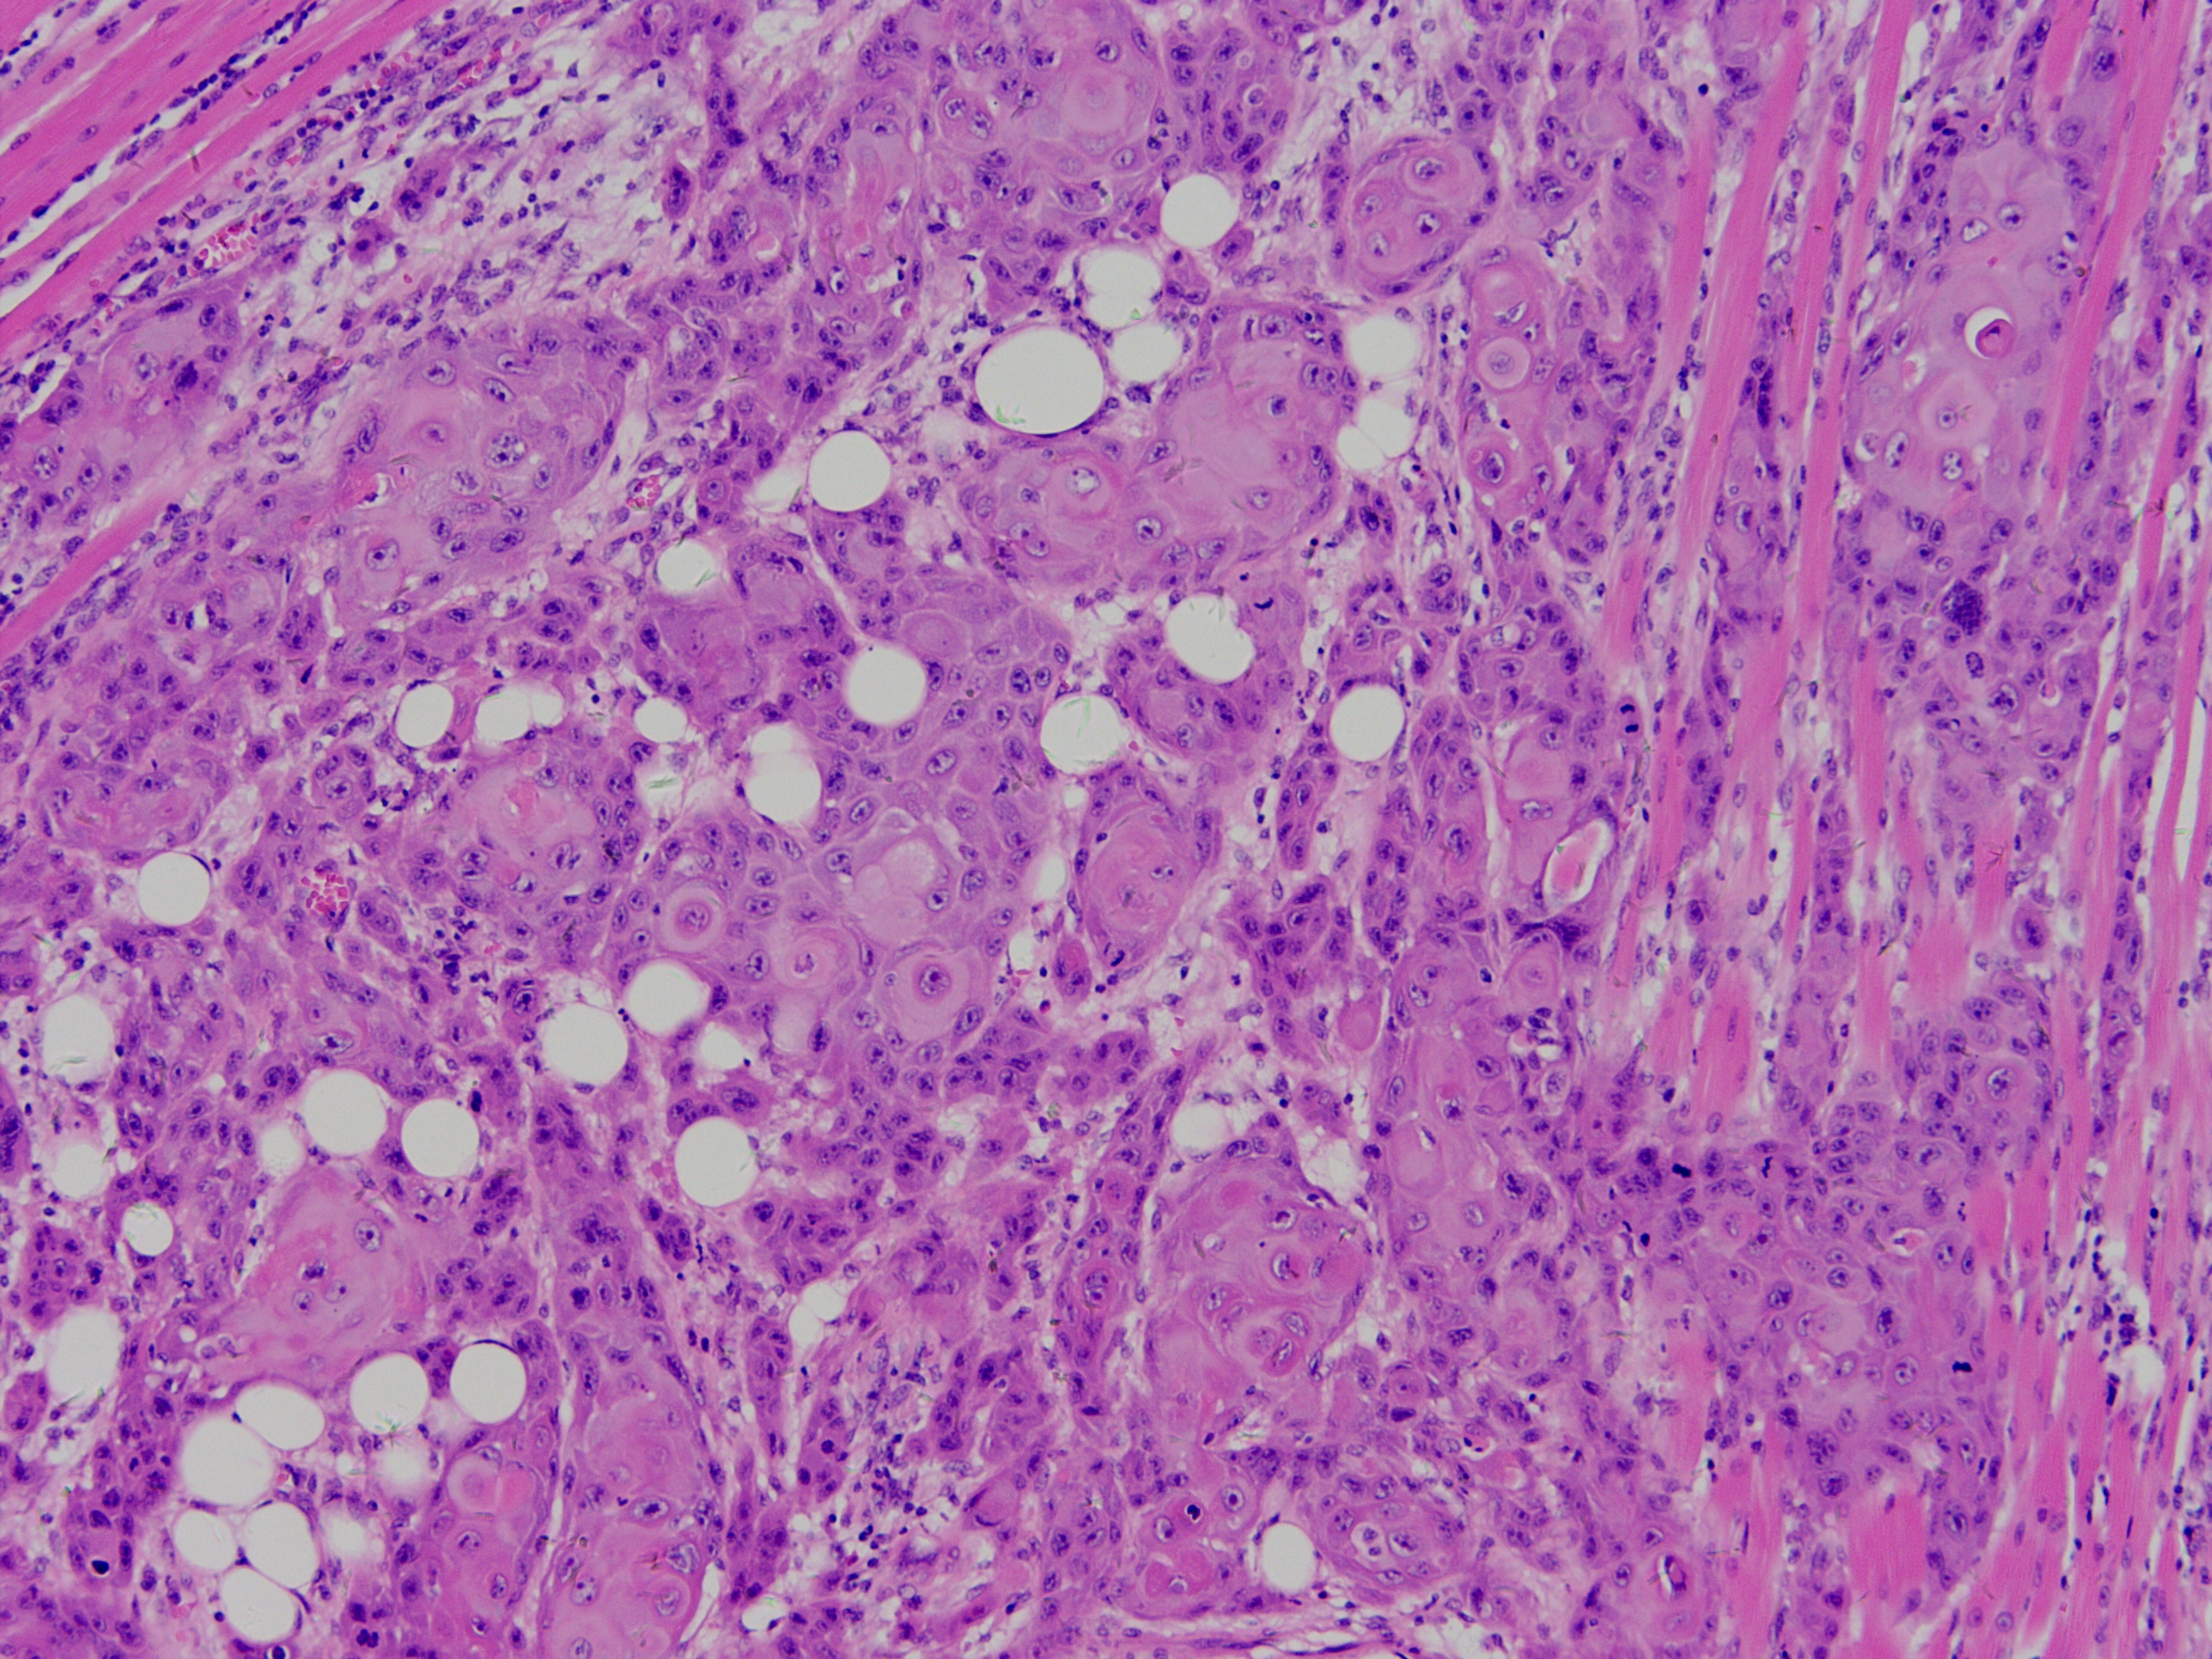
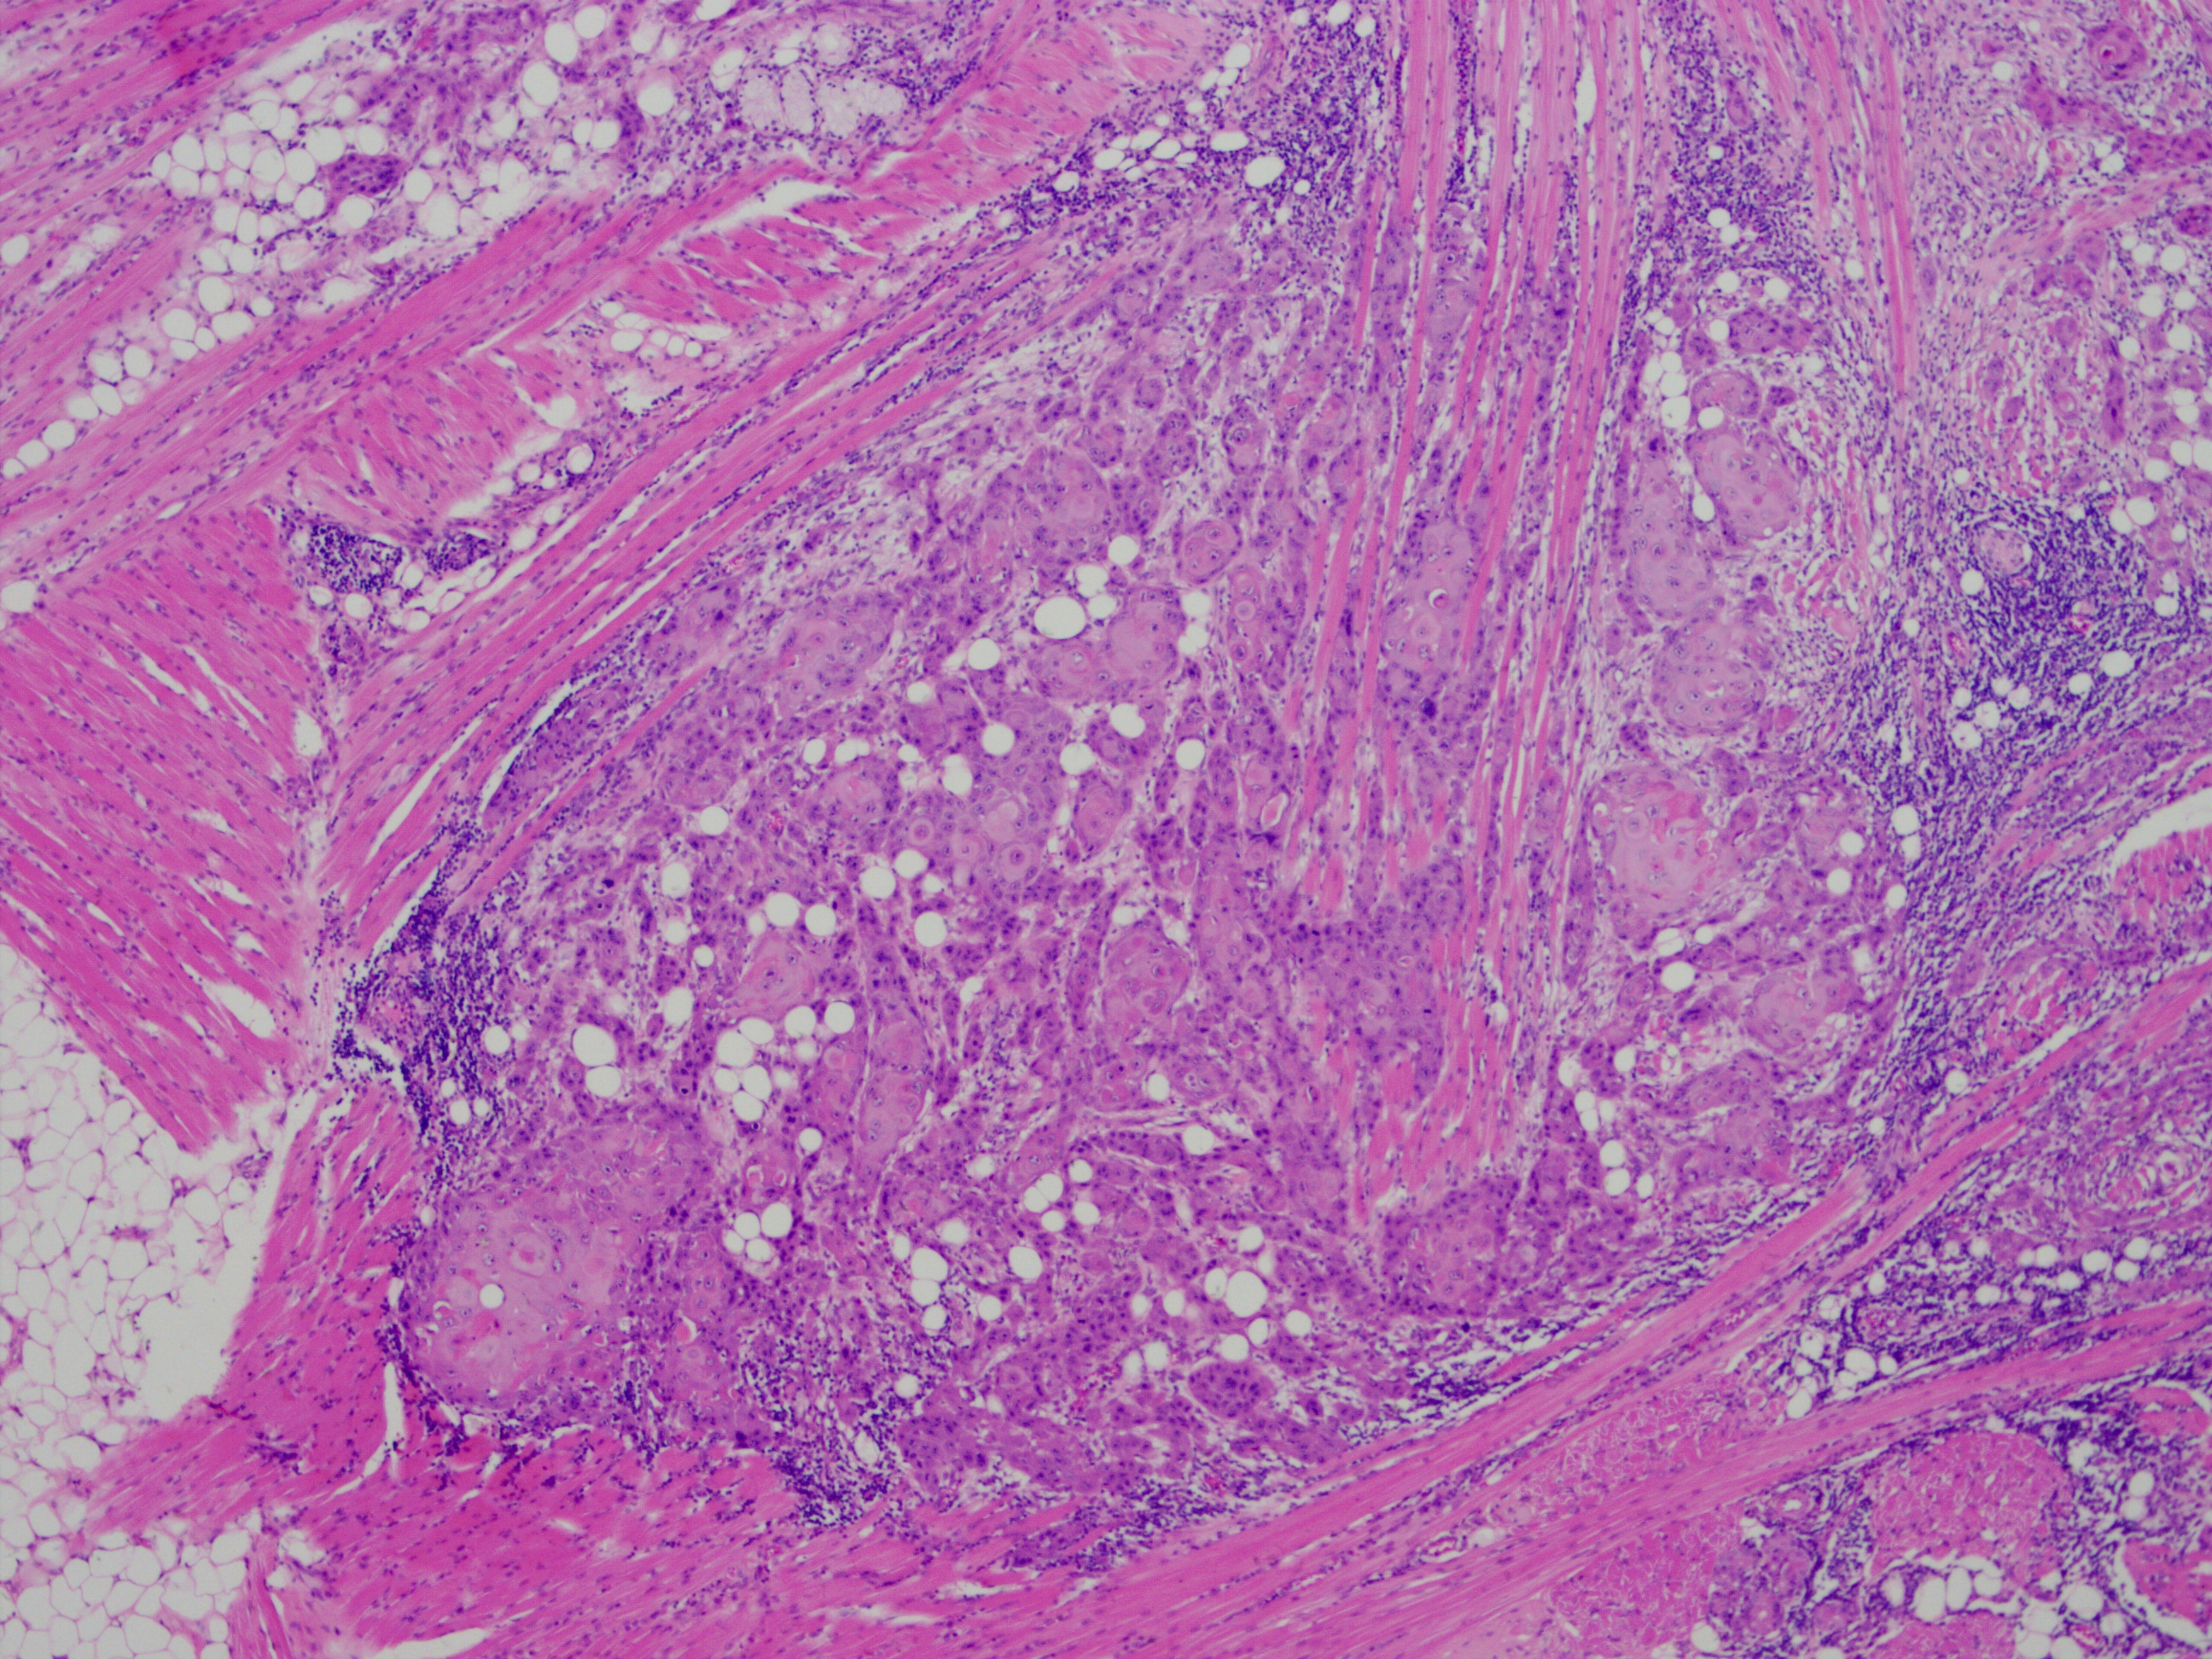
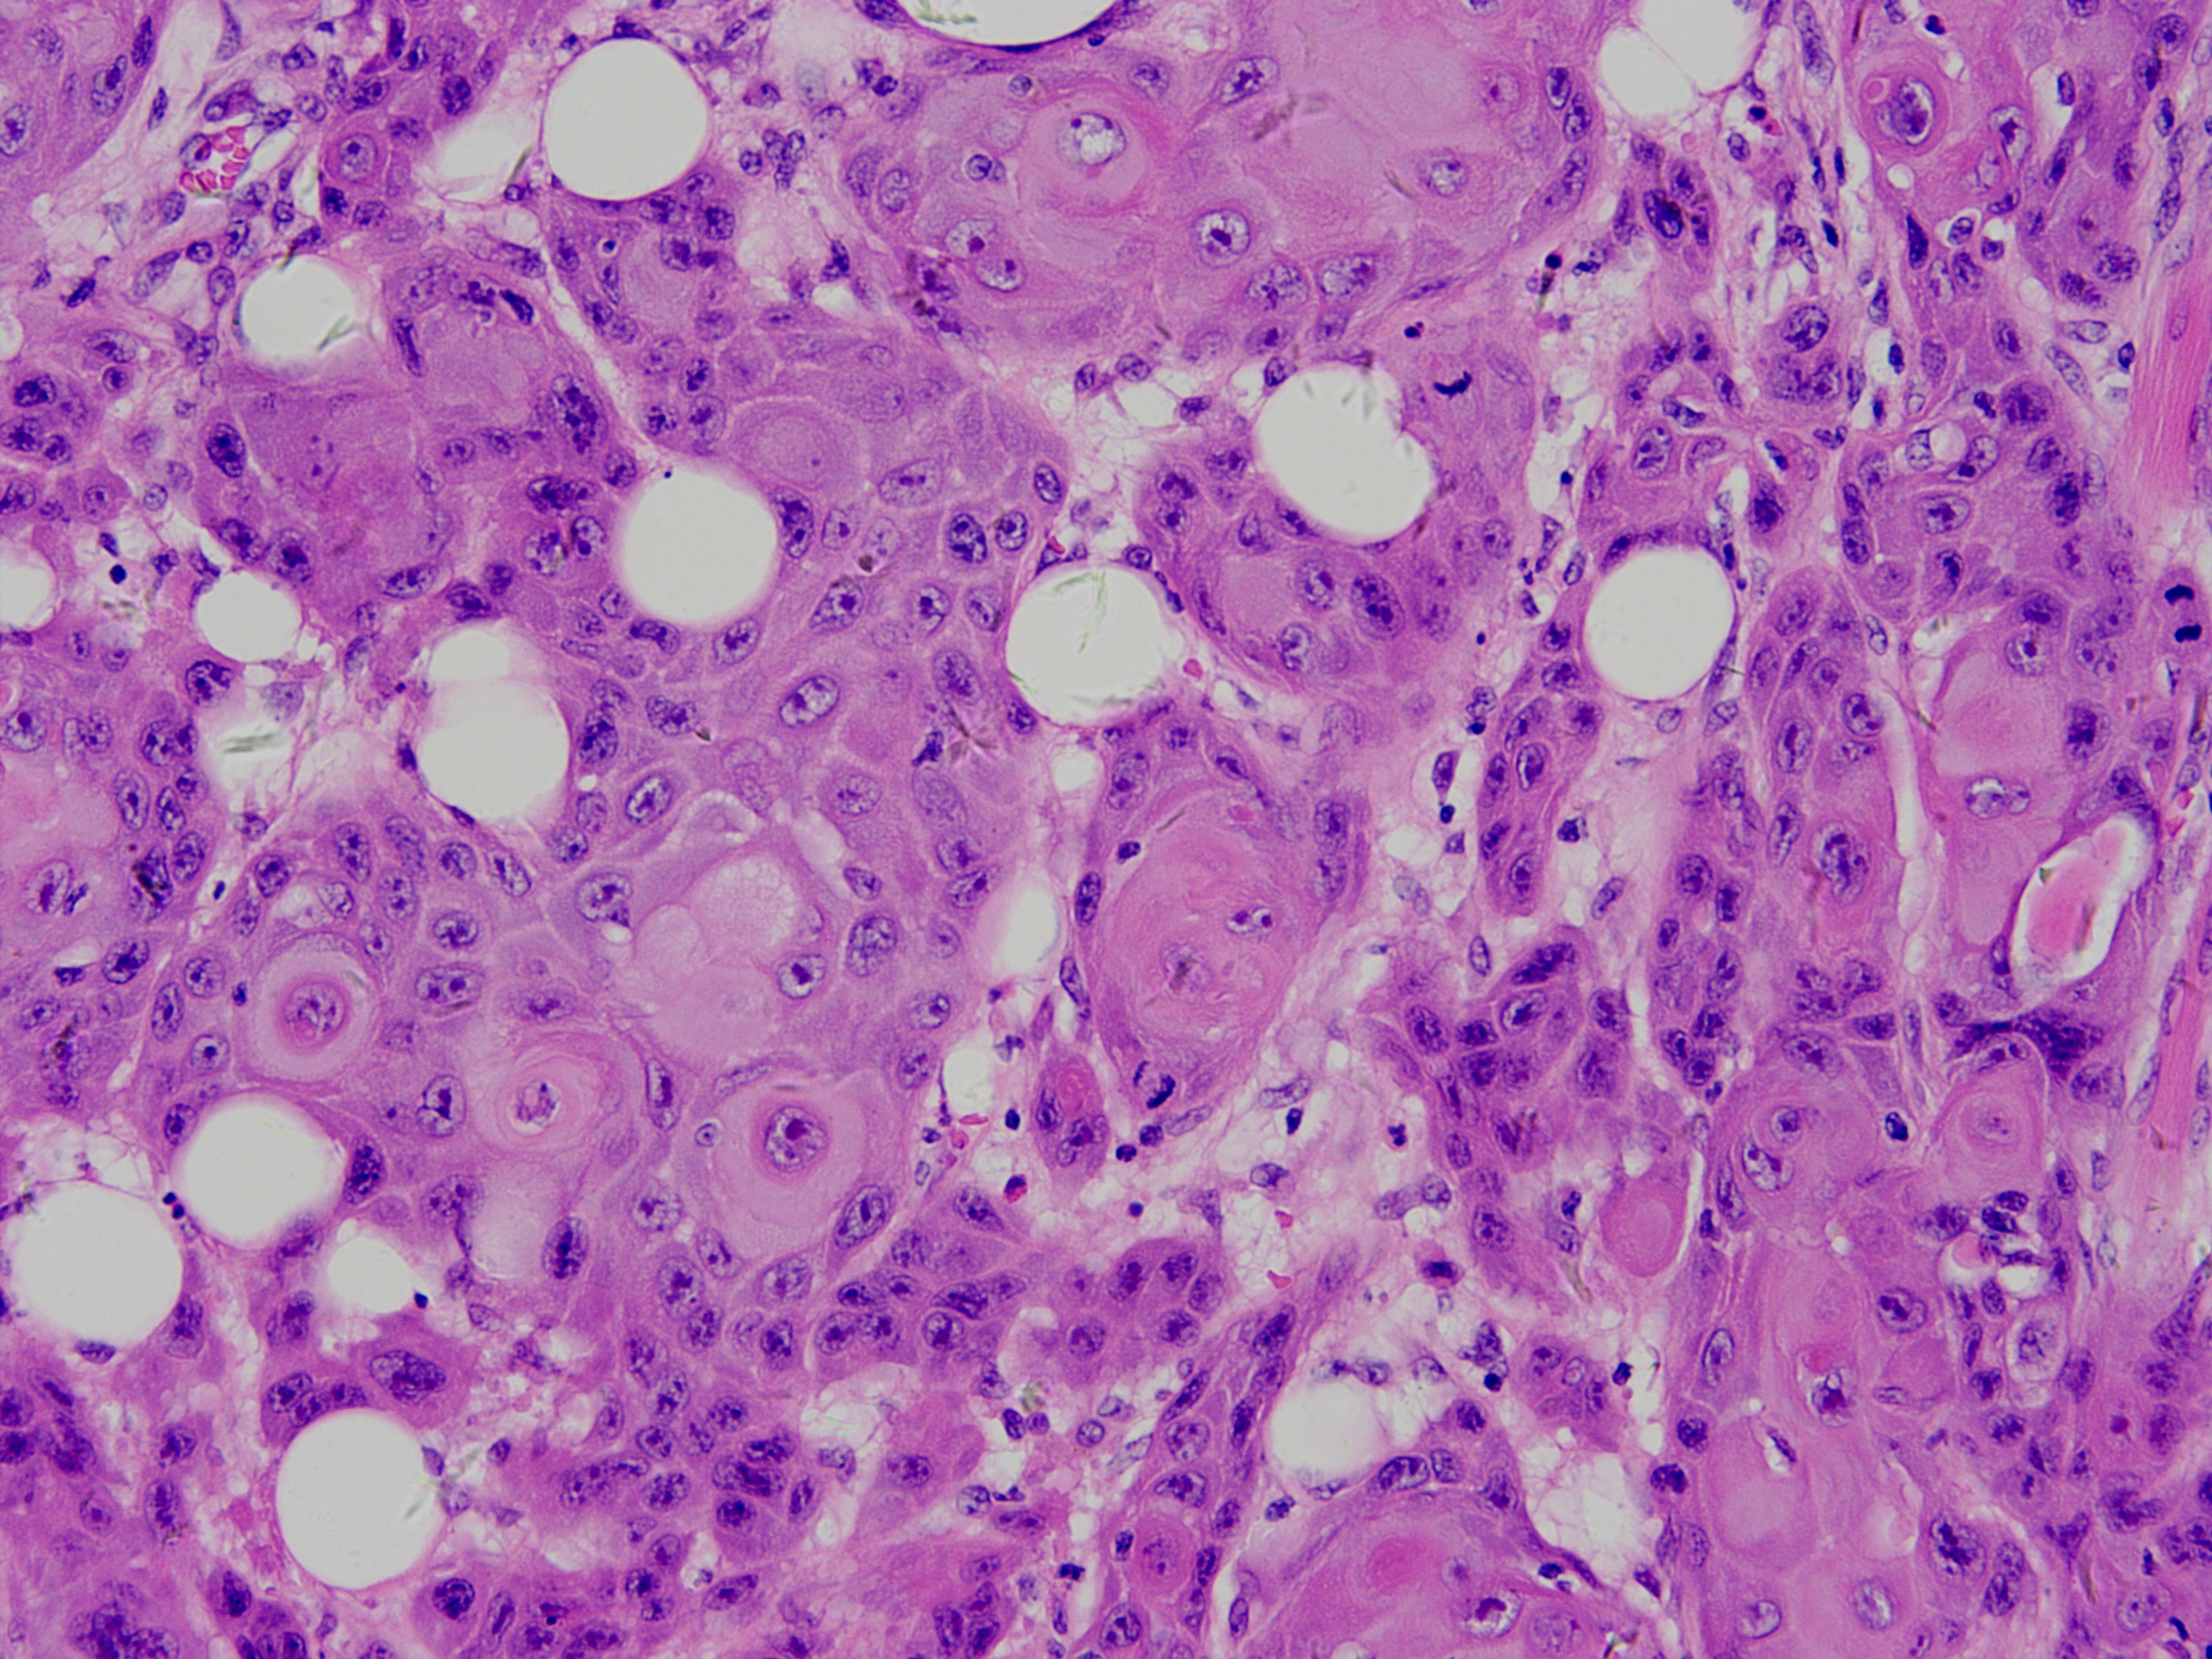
Histology of a lesion of the tongue (H&E). The pathologist photographed the central part of the tumor at total magnifications of 100×, 40× and 200×, in that order.
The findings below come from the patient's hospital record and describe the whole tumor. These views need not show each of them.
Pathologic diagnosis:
Squamous cell carcinoma (SCC), well differentiated.
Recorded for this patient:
Recorded findings include perineural invasion and lymph node metastasis. The record does not list intravascular tumor emboli. The resection margin was recorded as clear of tumor.